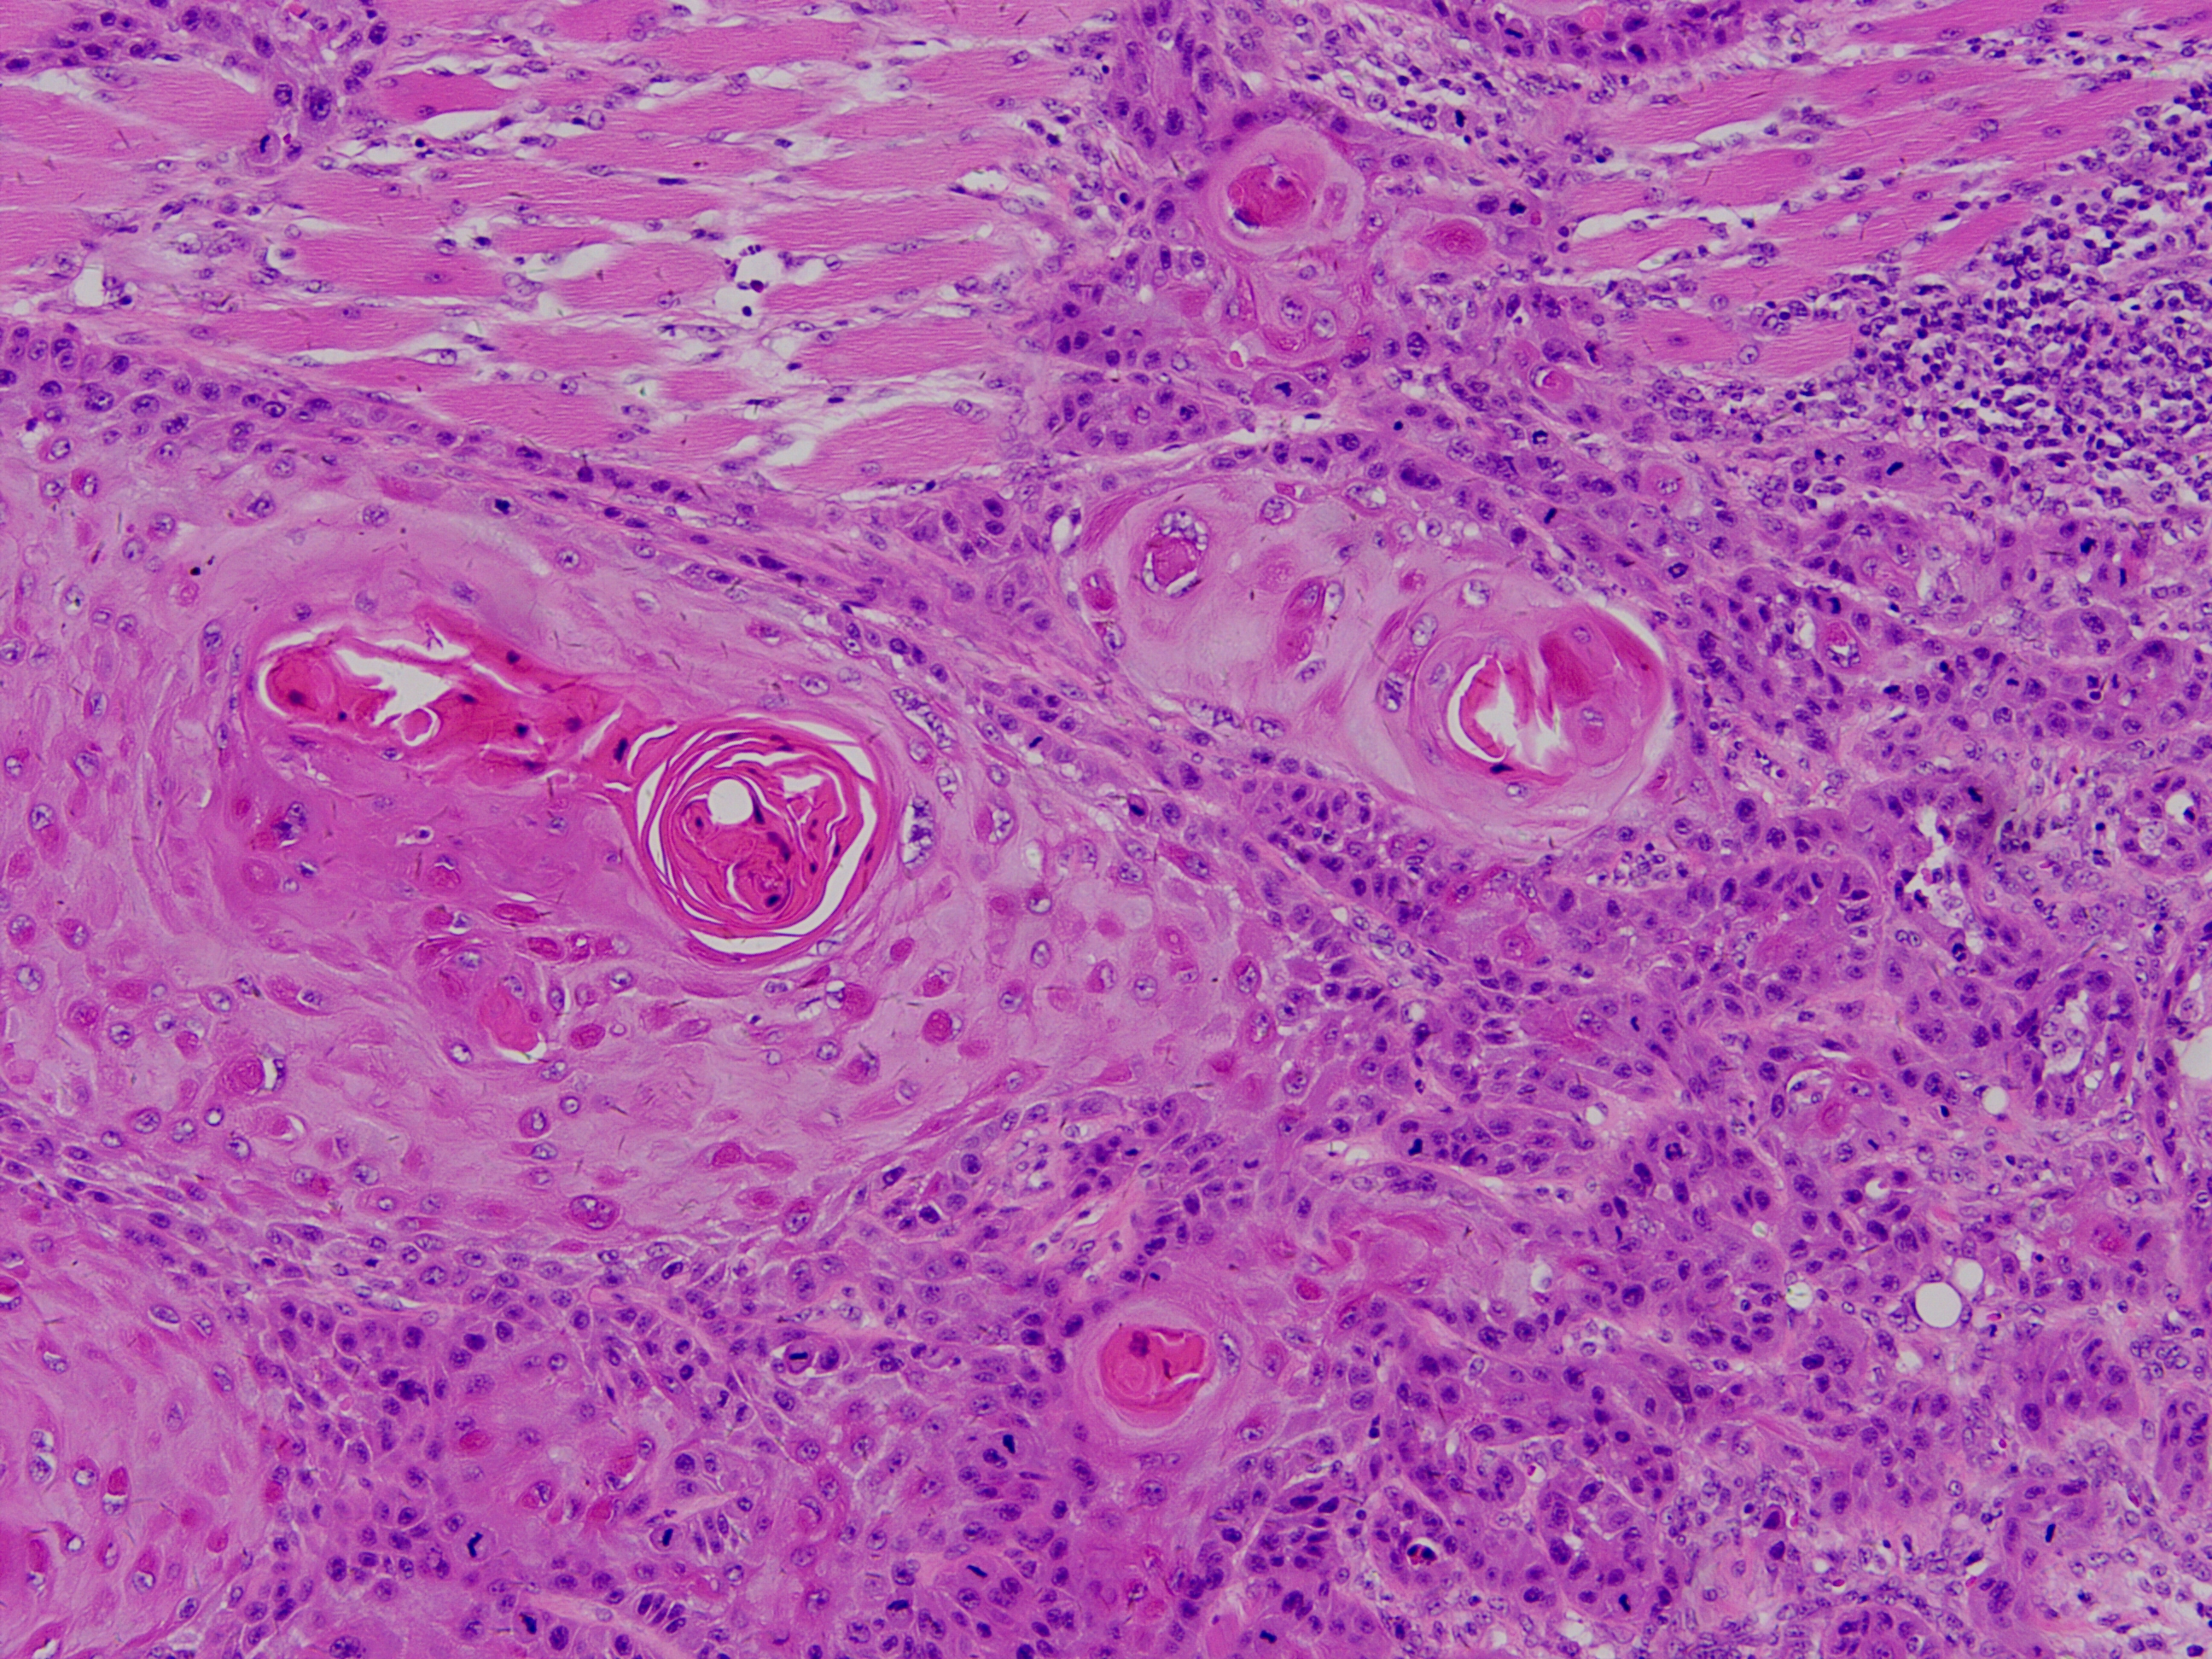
(H&E, total magnification 100×)
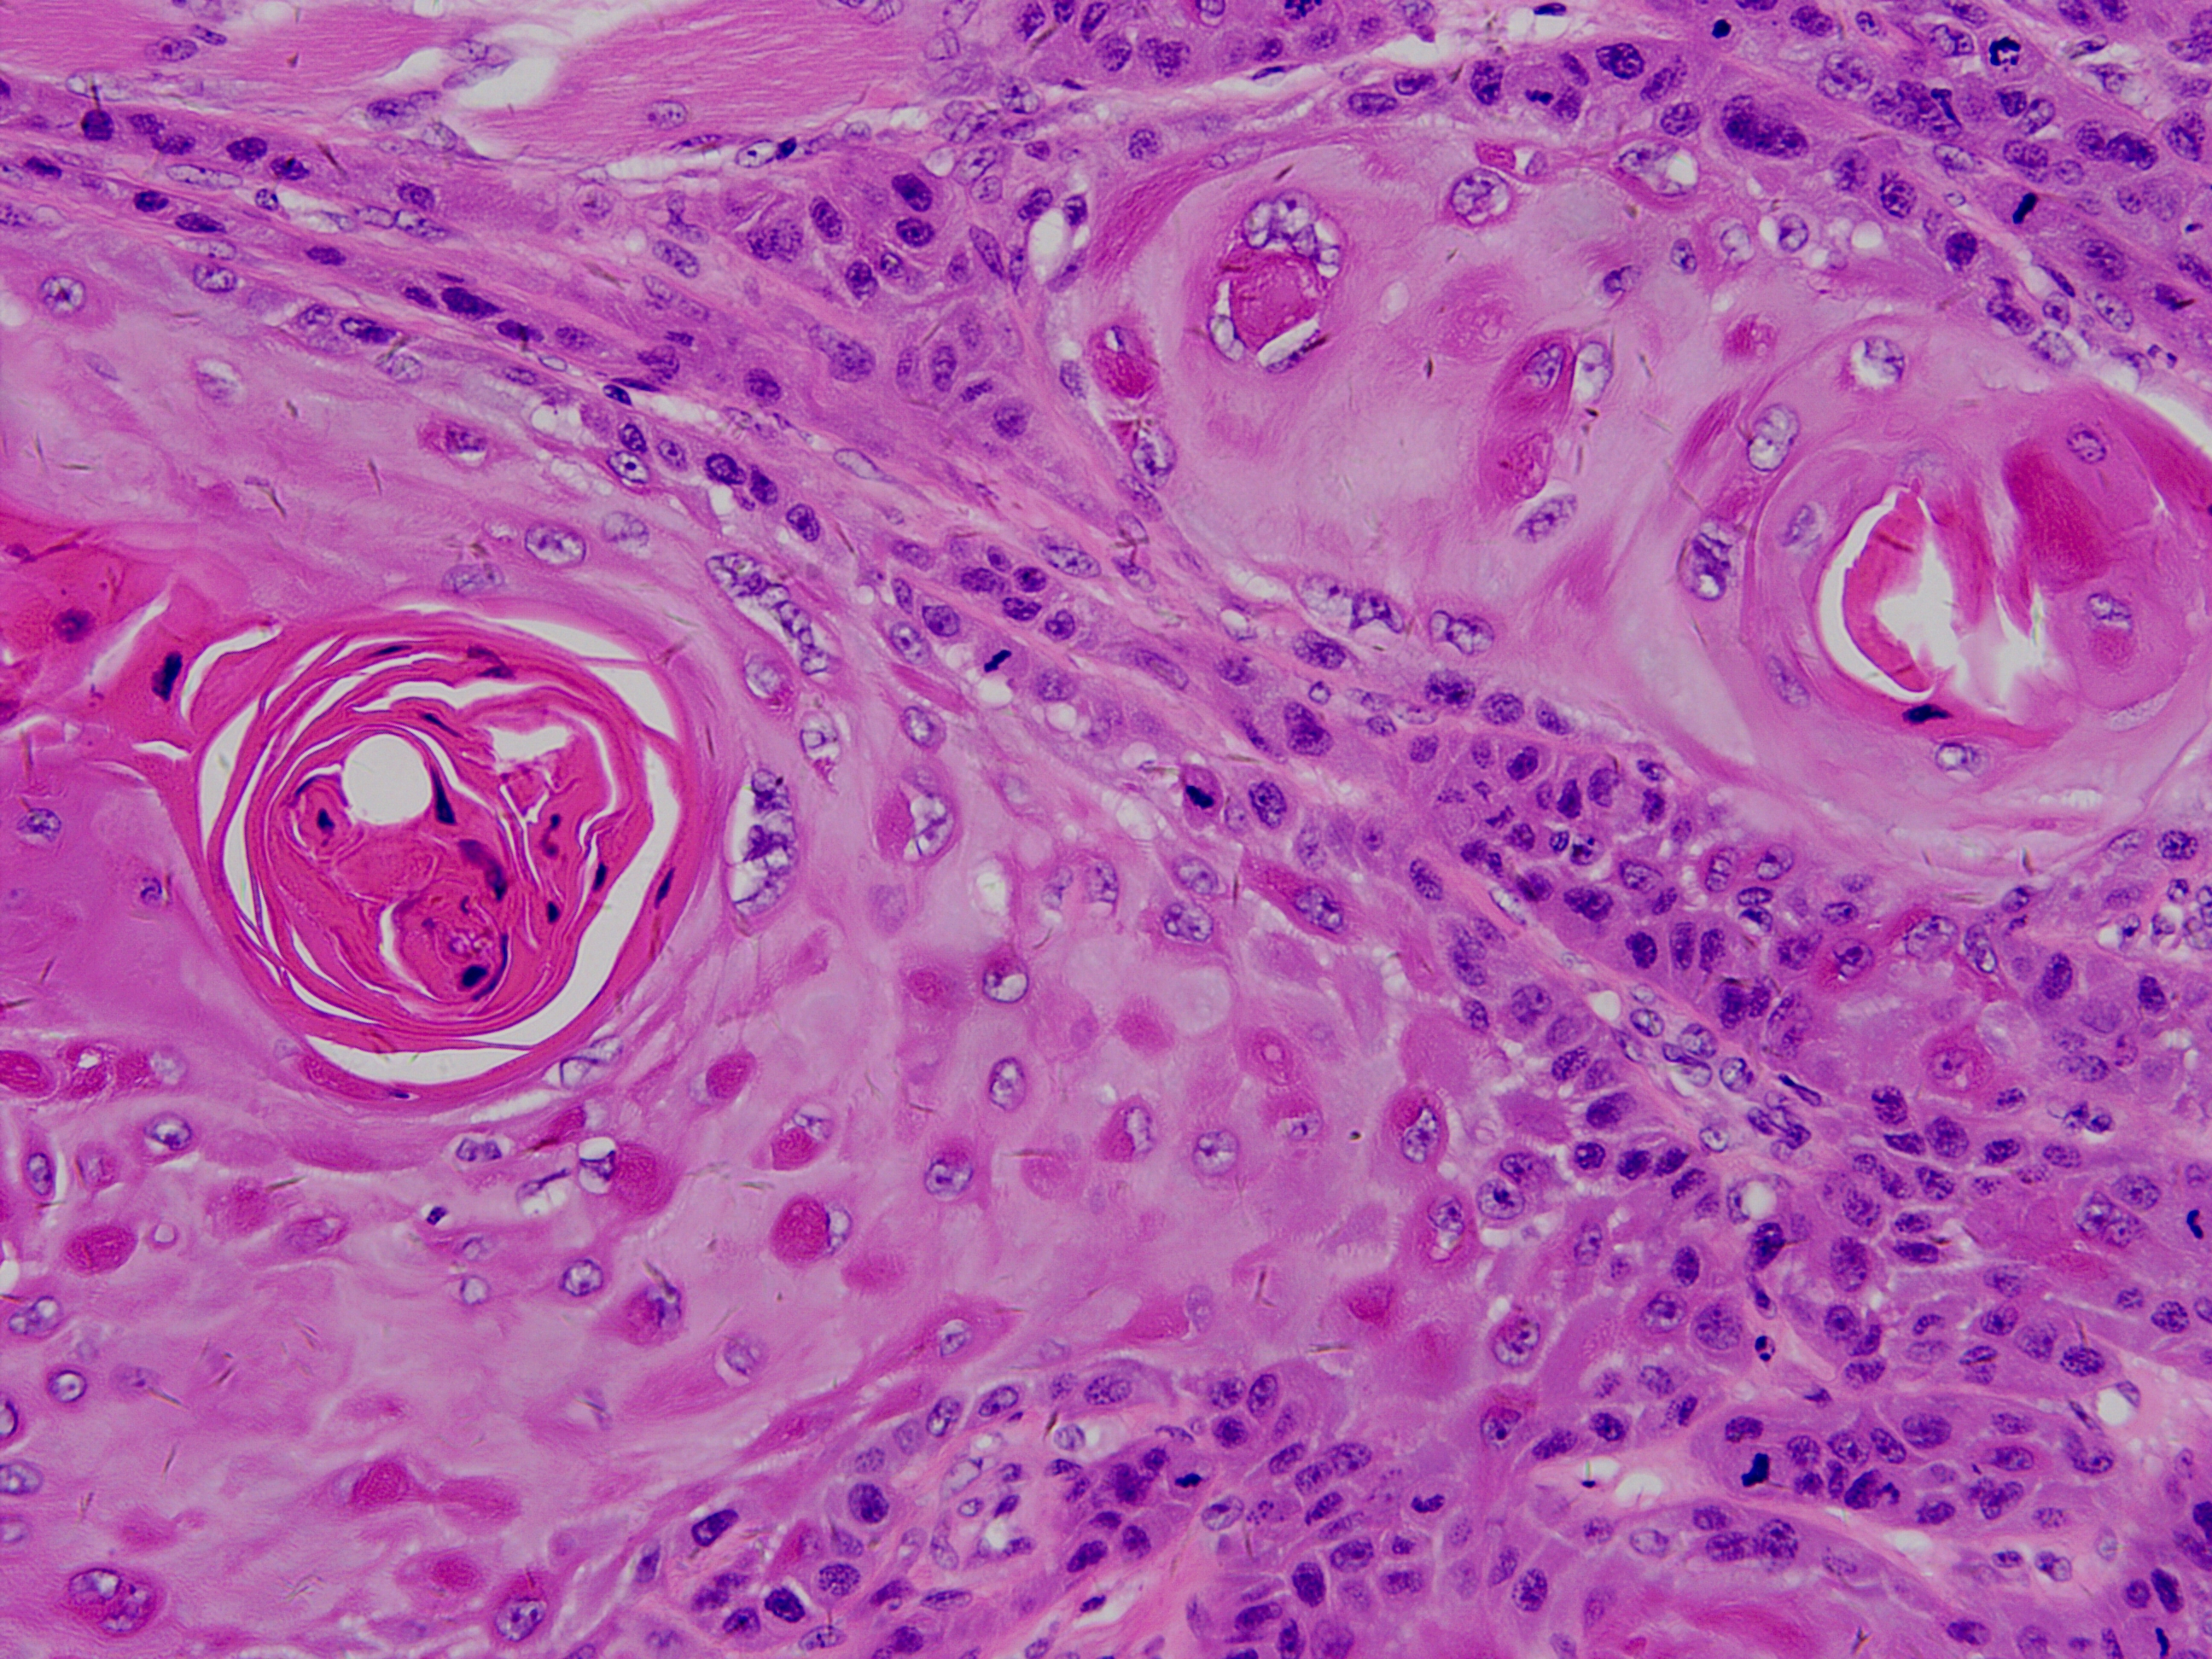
(H&E, total magnification 200×)
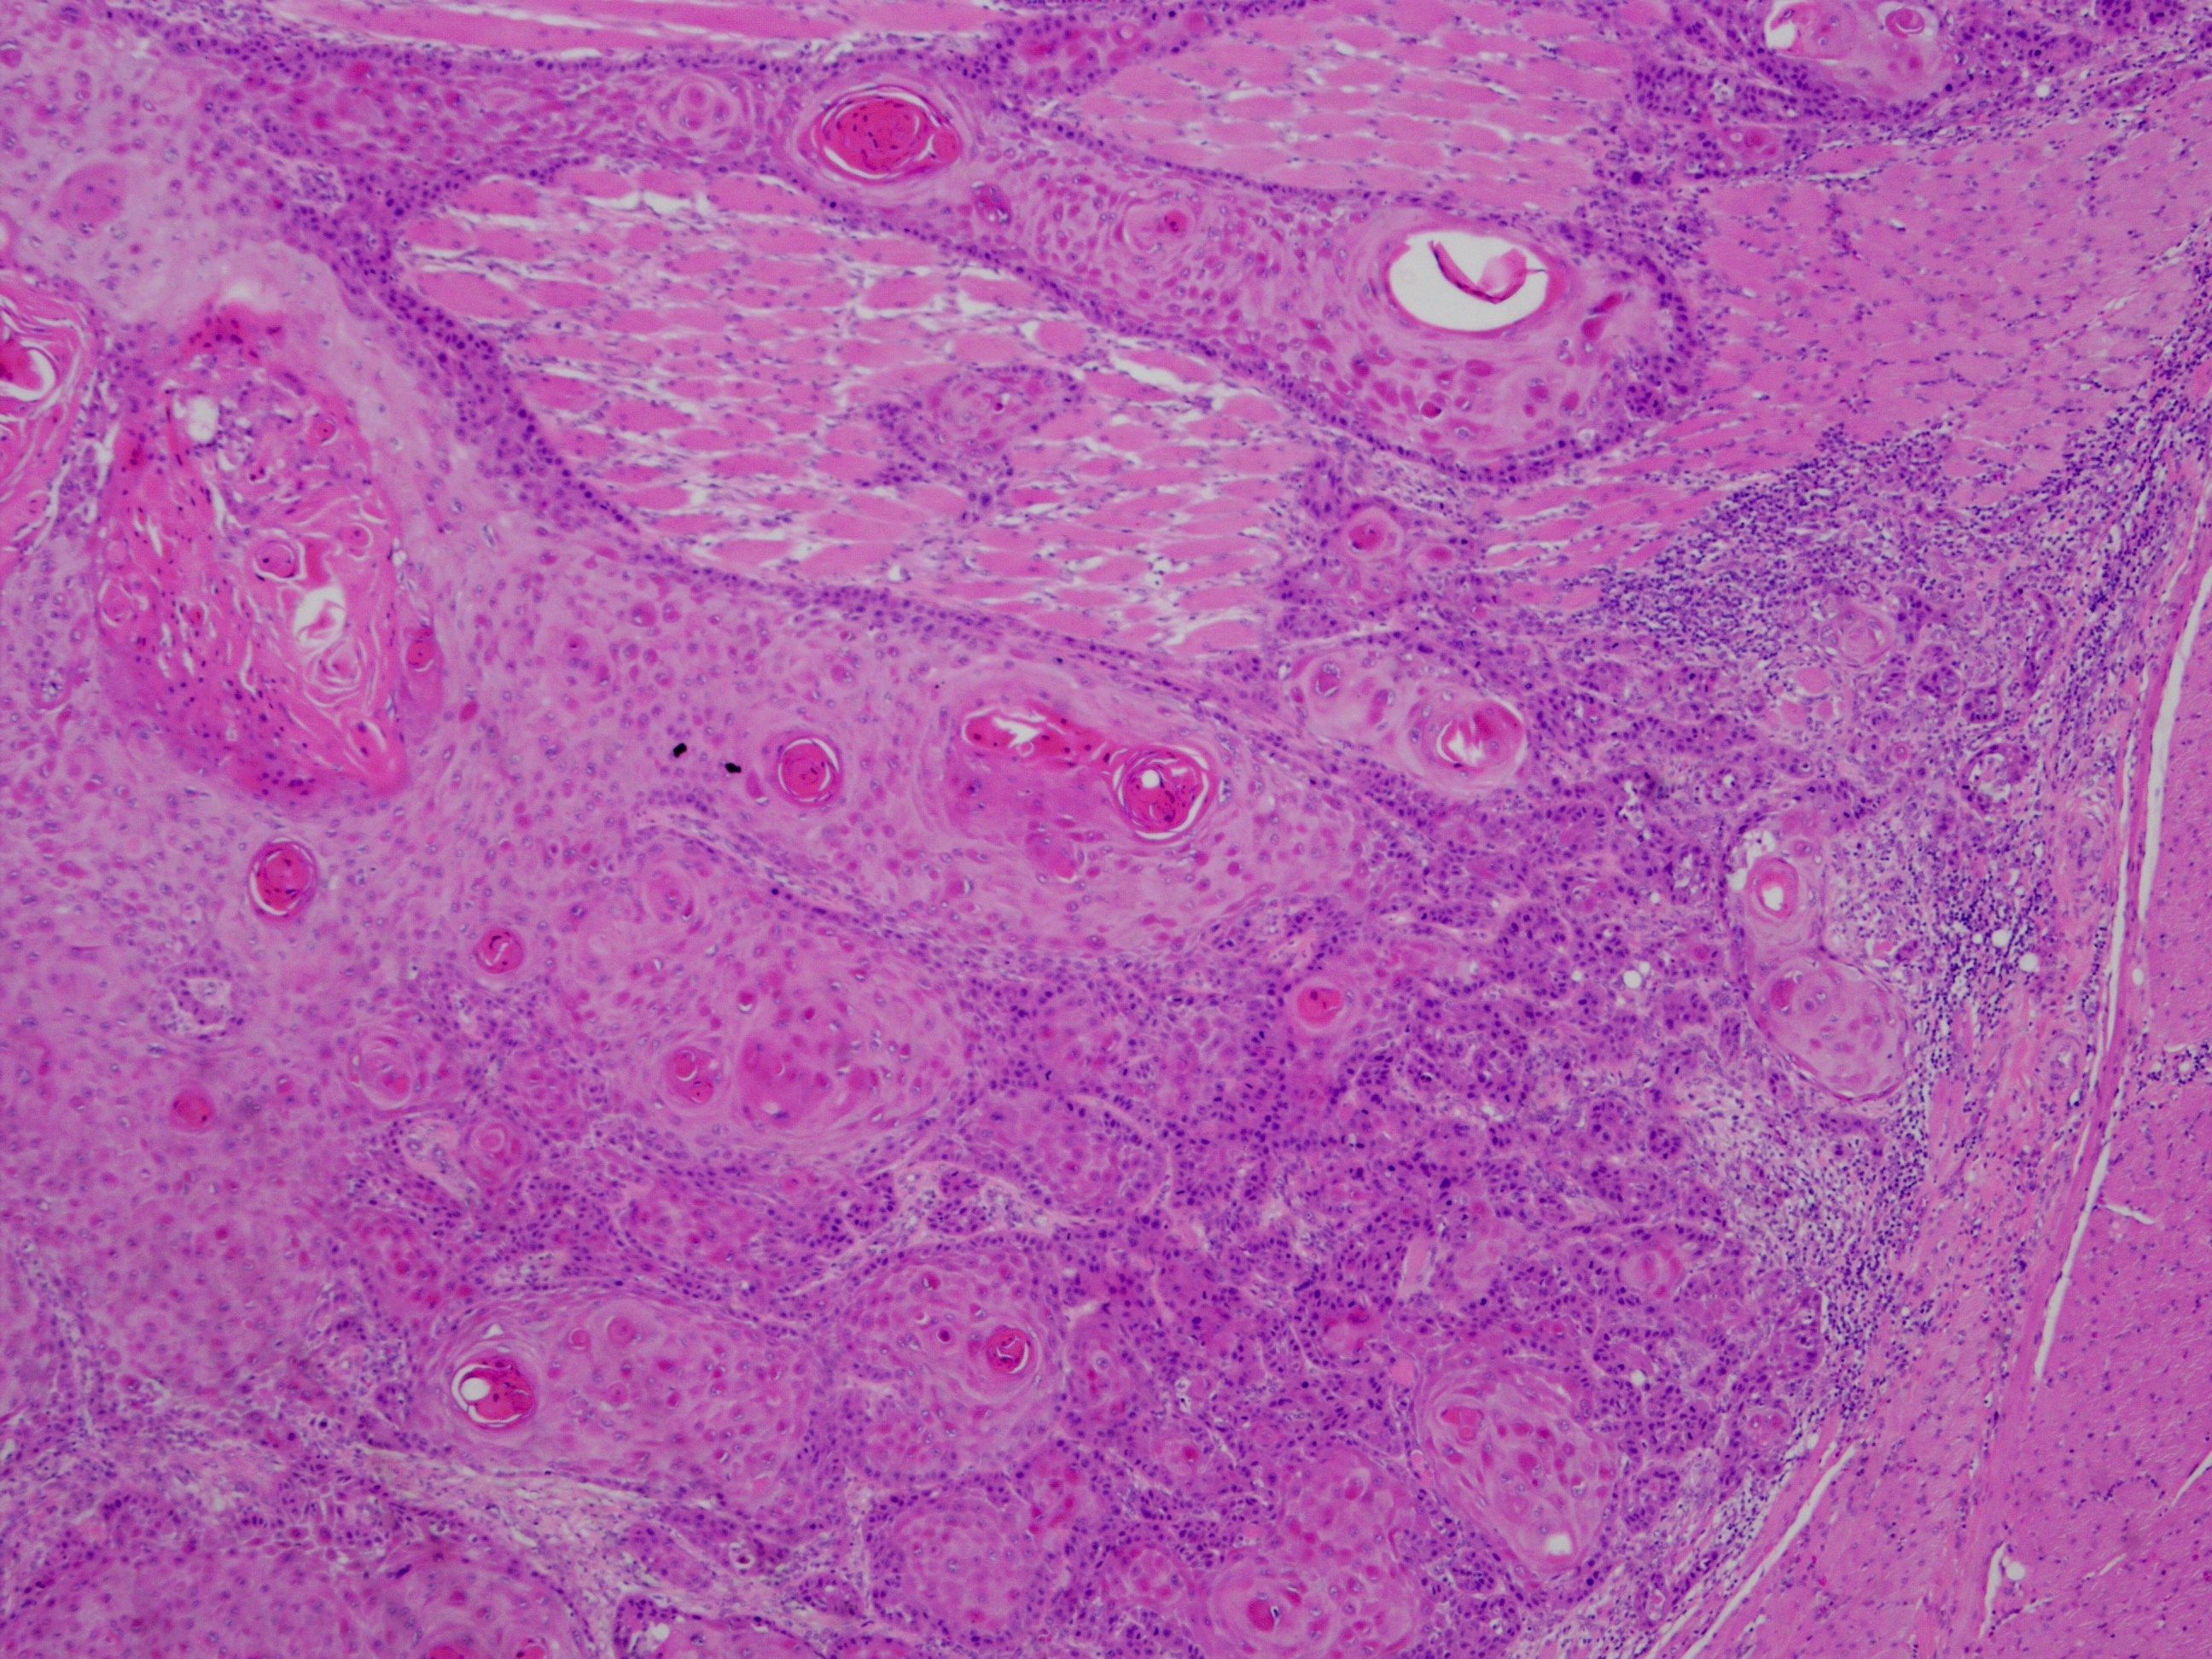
(H&E, total magnification 40×)
H&E section from the tongue showing the center of the lesion.
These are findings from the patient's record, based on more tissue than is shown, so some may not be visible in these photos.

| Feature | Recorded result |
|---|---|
| Diagnosis | squamous cell carcinoma |
| Histologic grade | moderately differentiated |
| Vascular invasion | not recorded |
| Perineural invasion | not recorded |
| Lymph node metastasis | not recorded |
| Resection margin | clear of tumor |